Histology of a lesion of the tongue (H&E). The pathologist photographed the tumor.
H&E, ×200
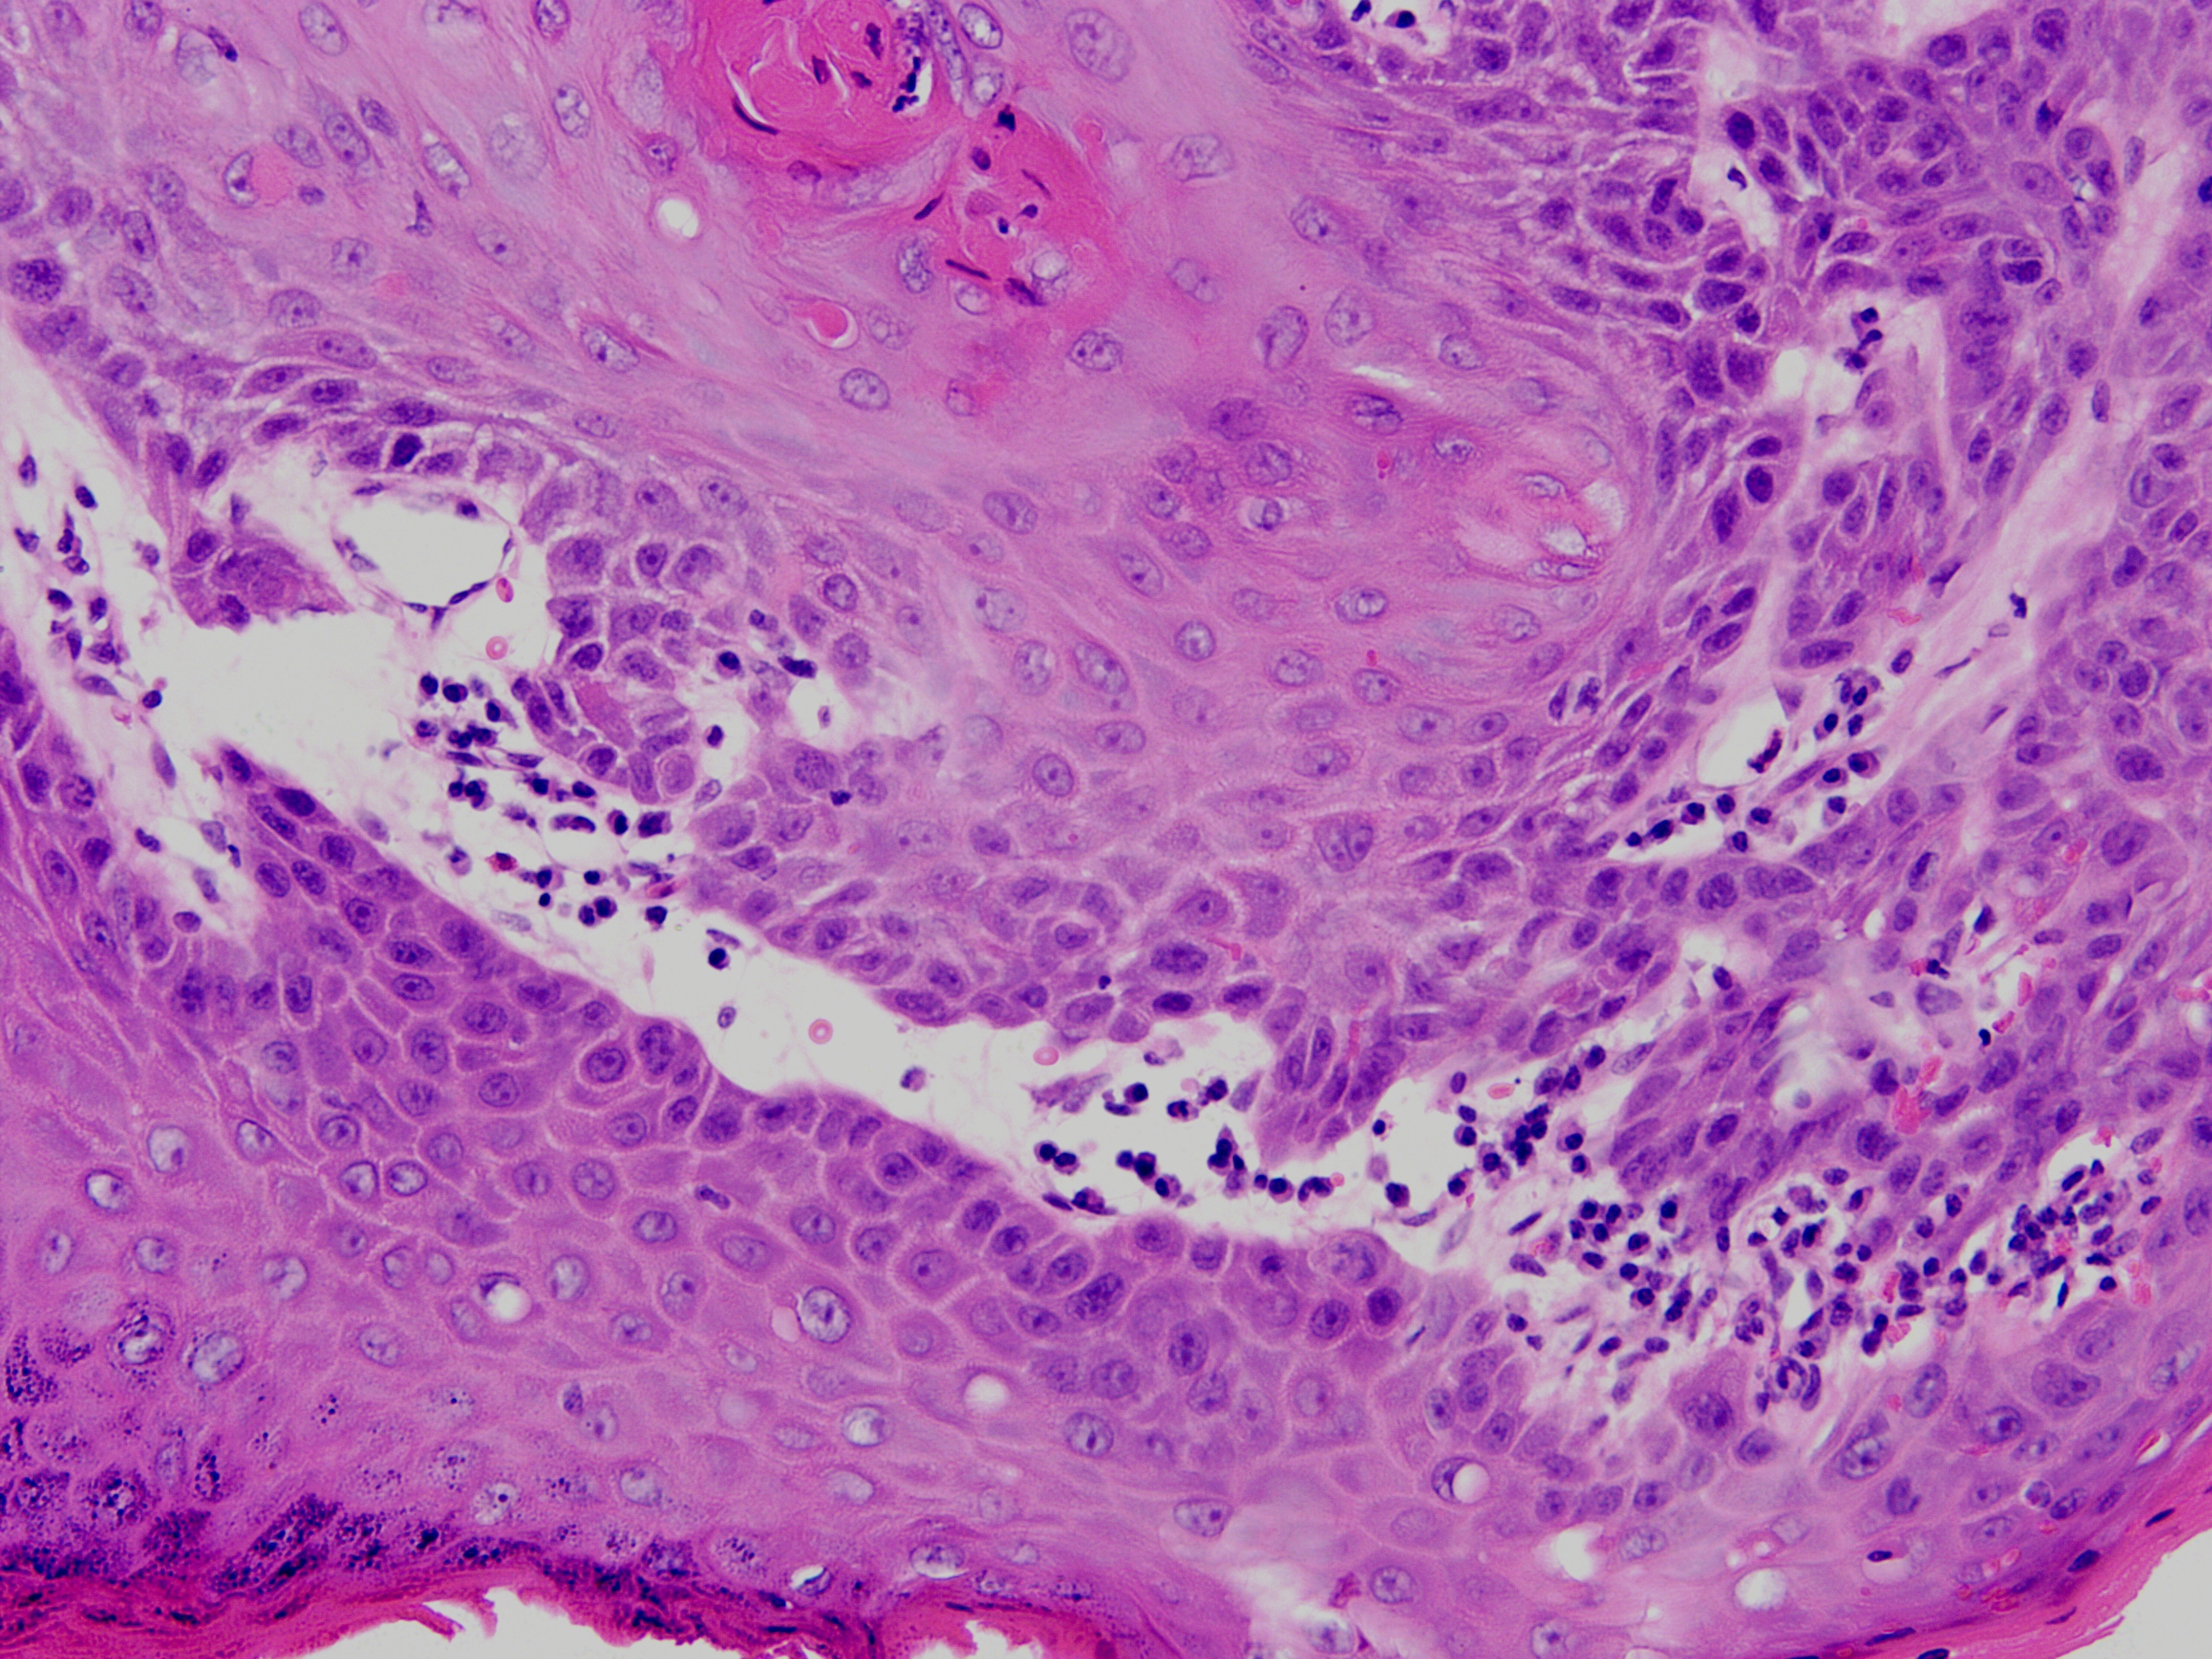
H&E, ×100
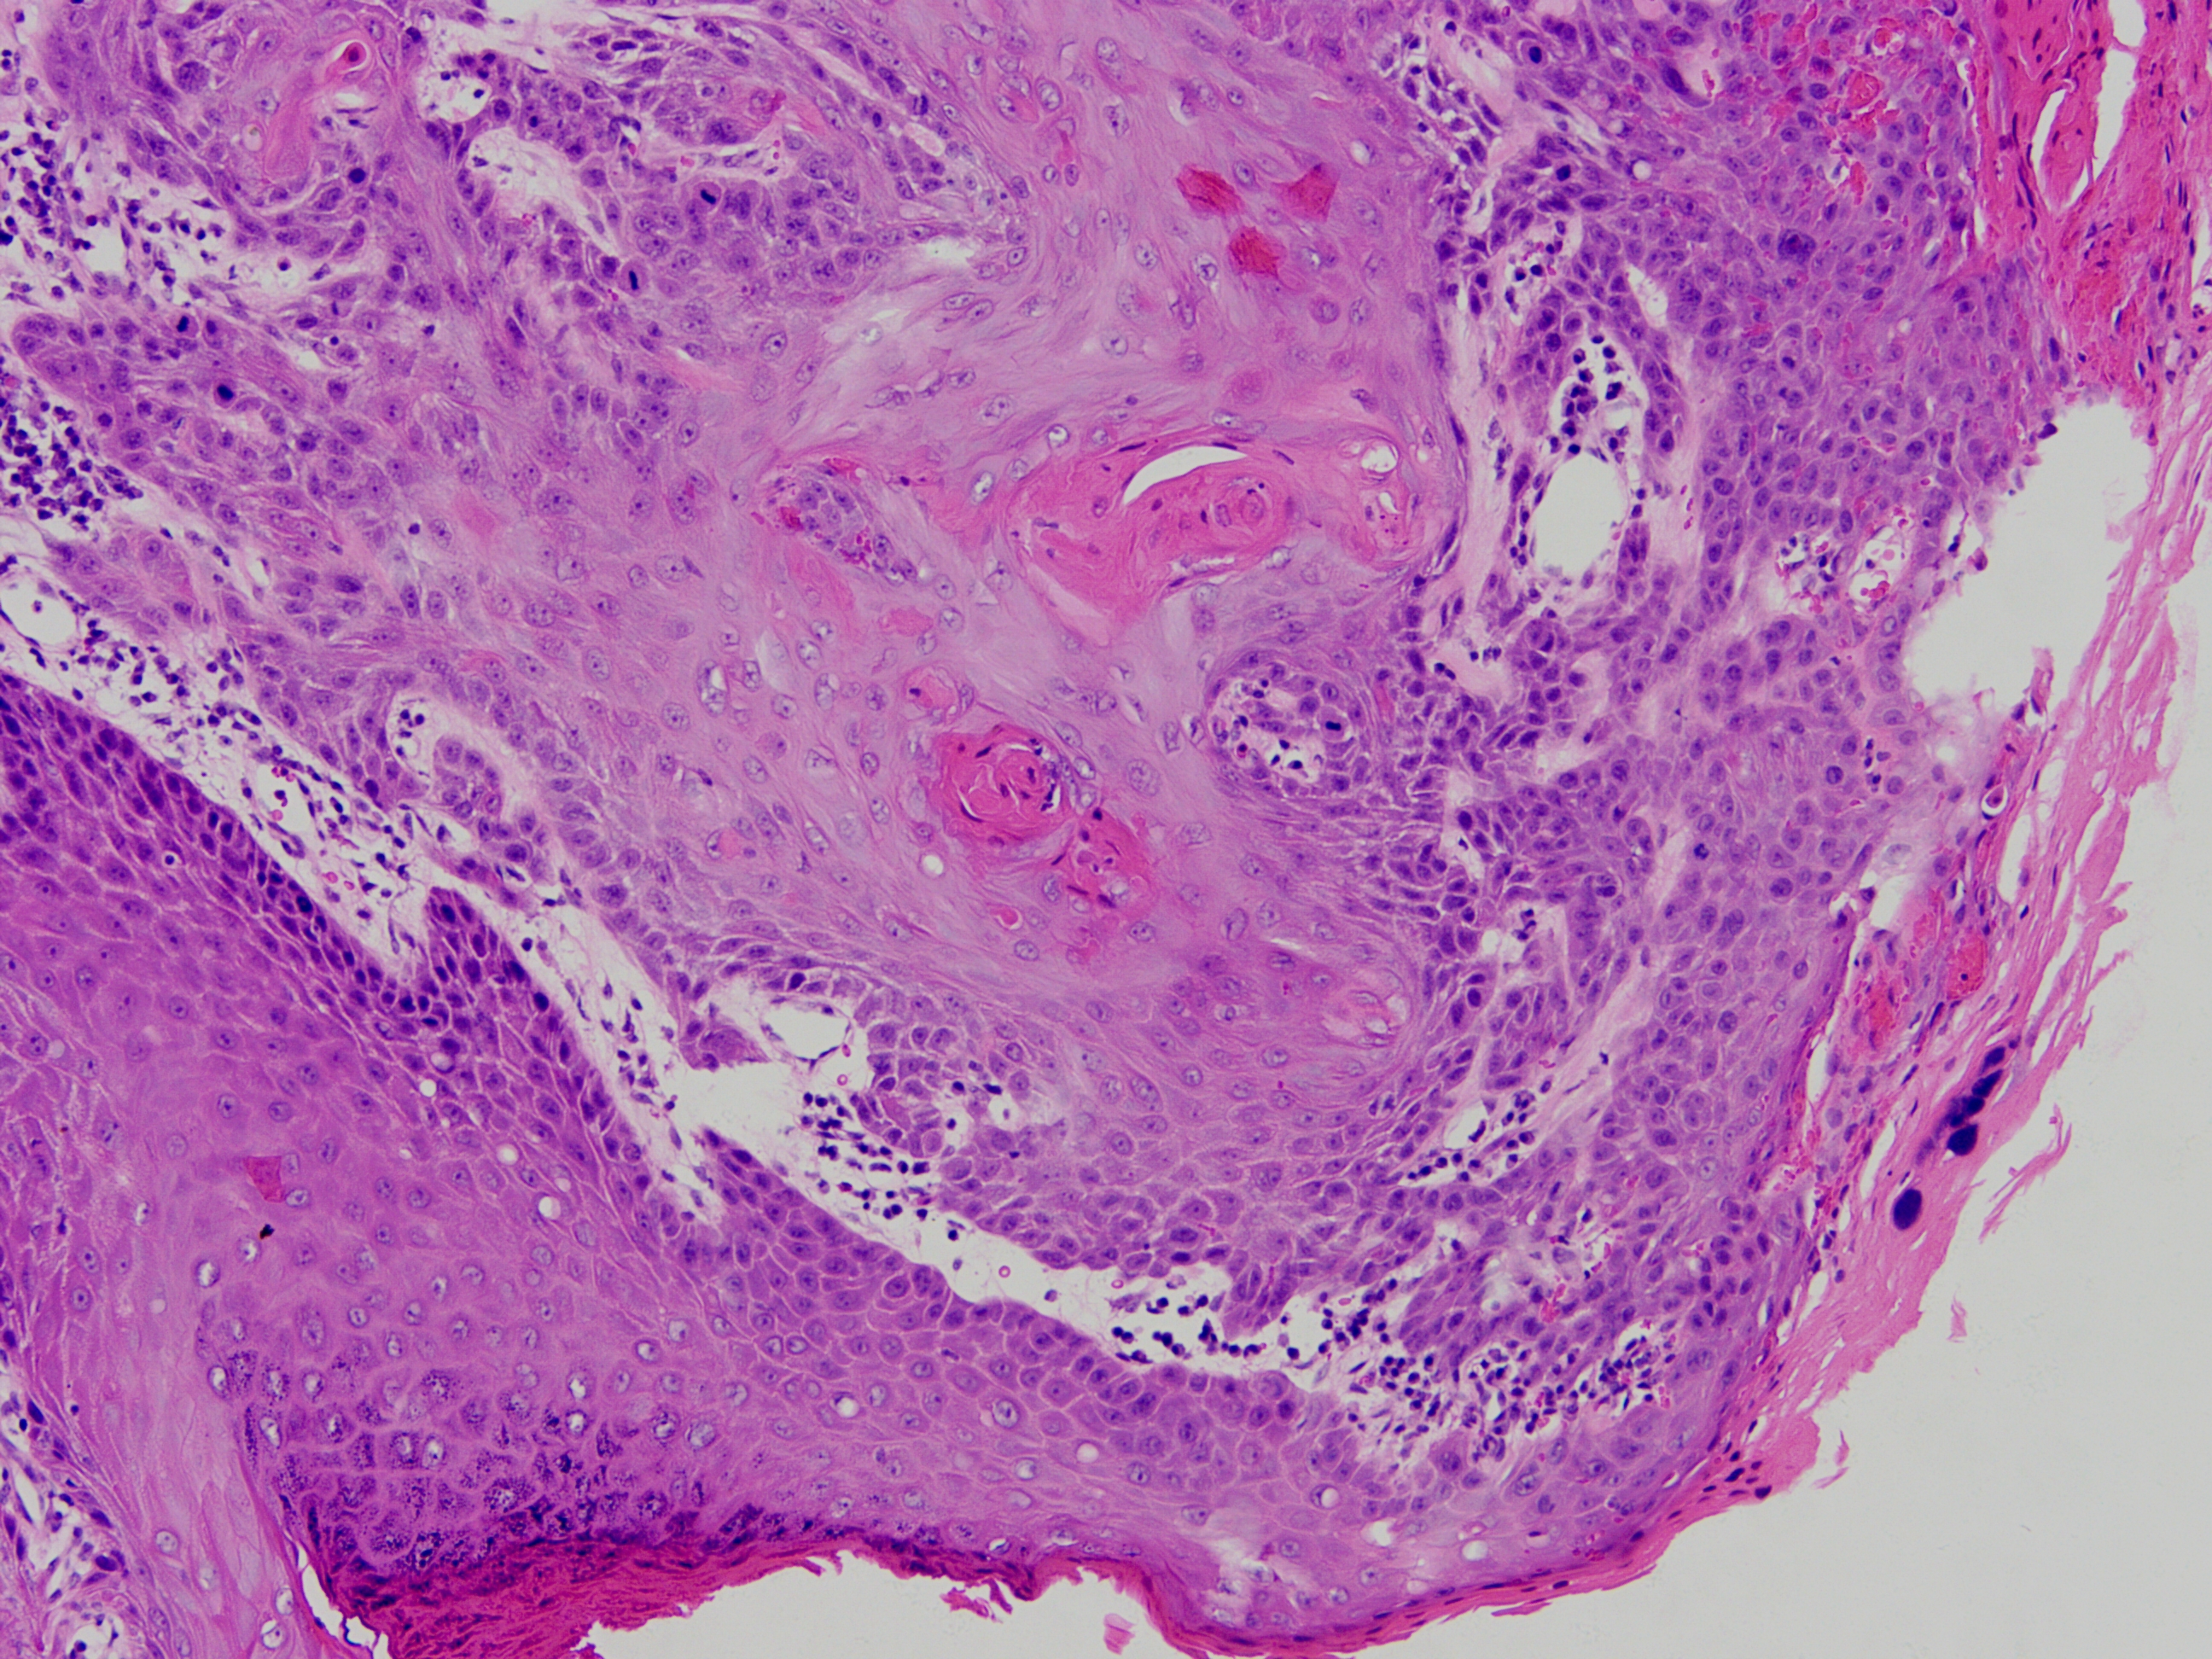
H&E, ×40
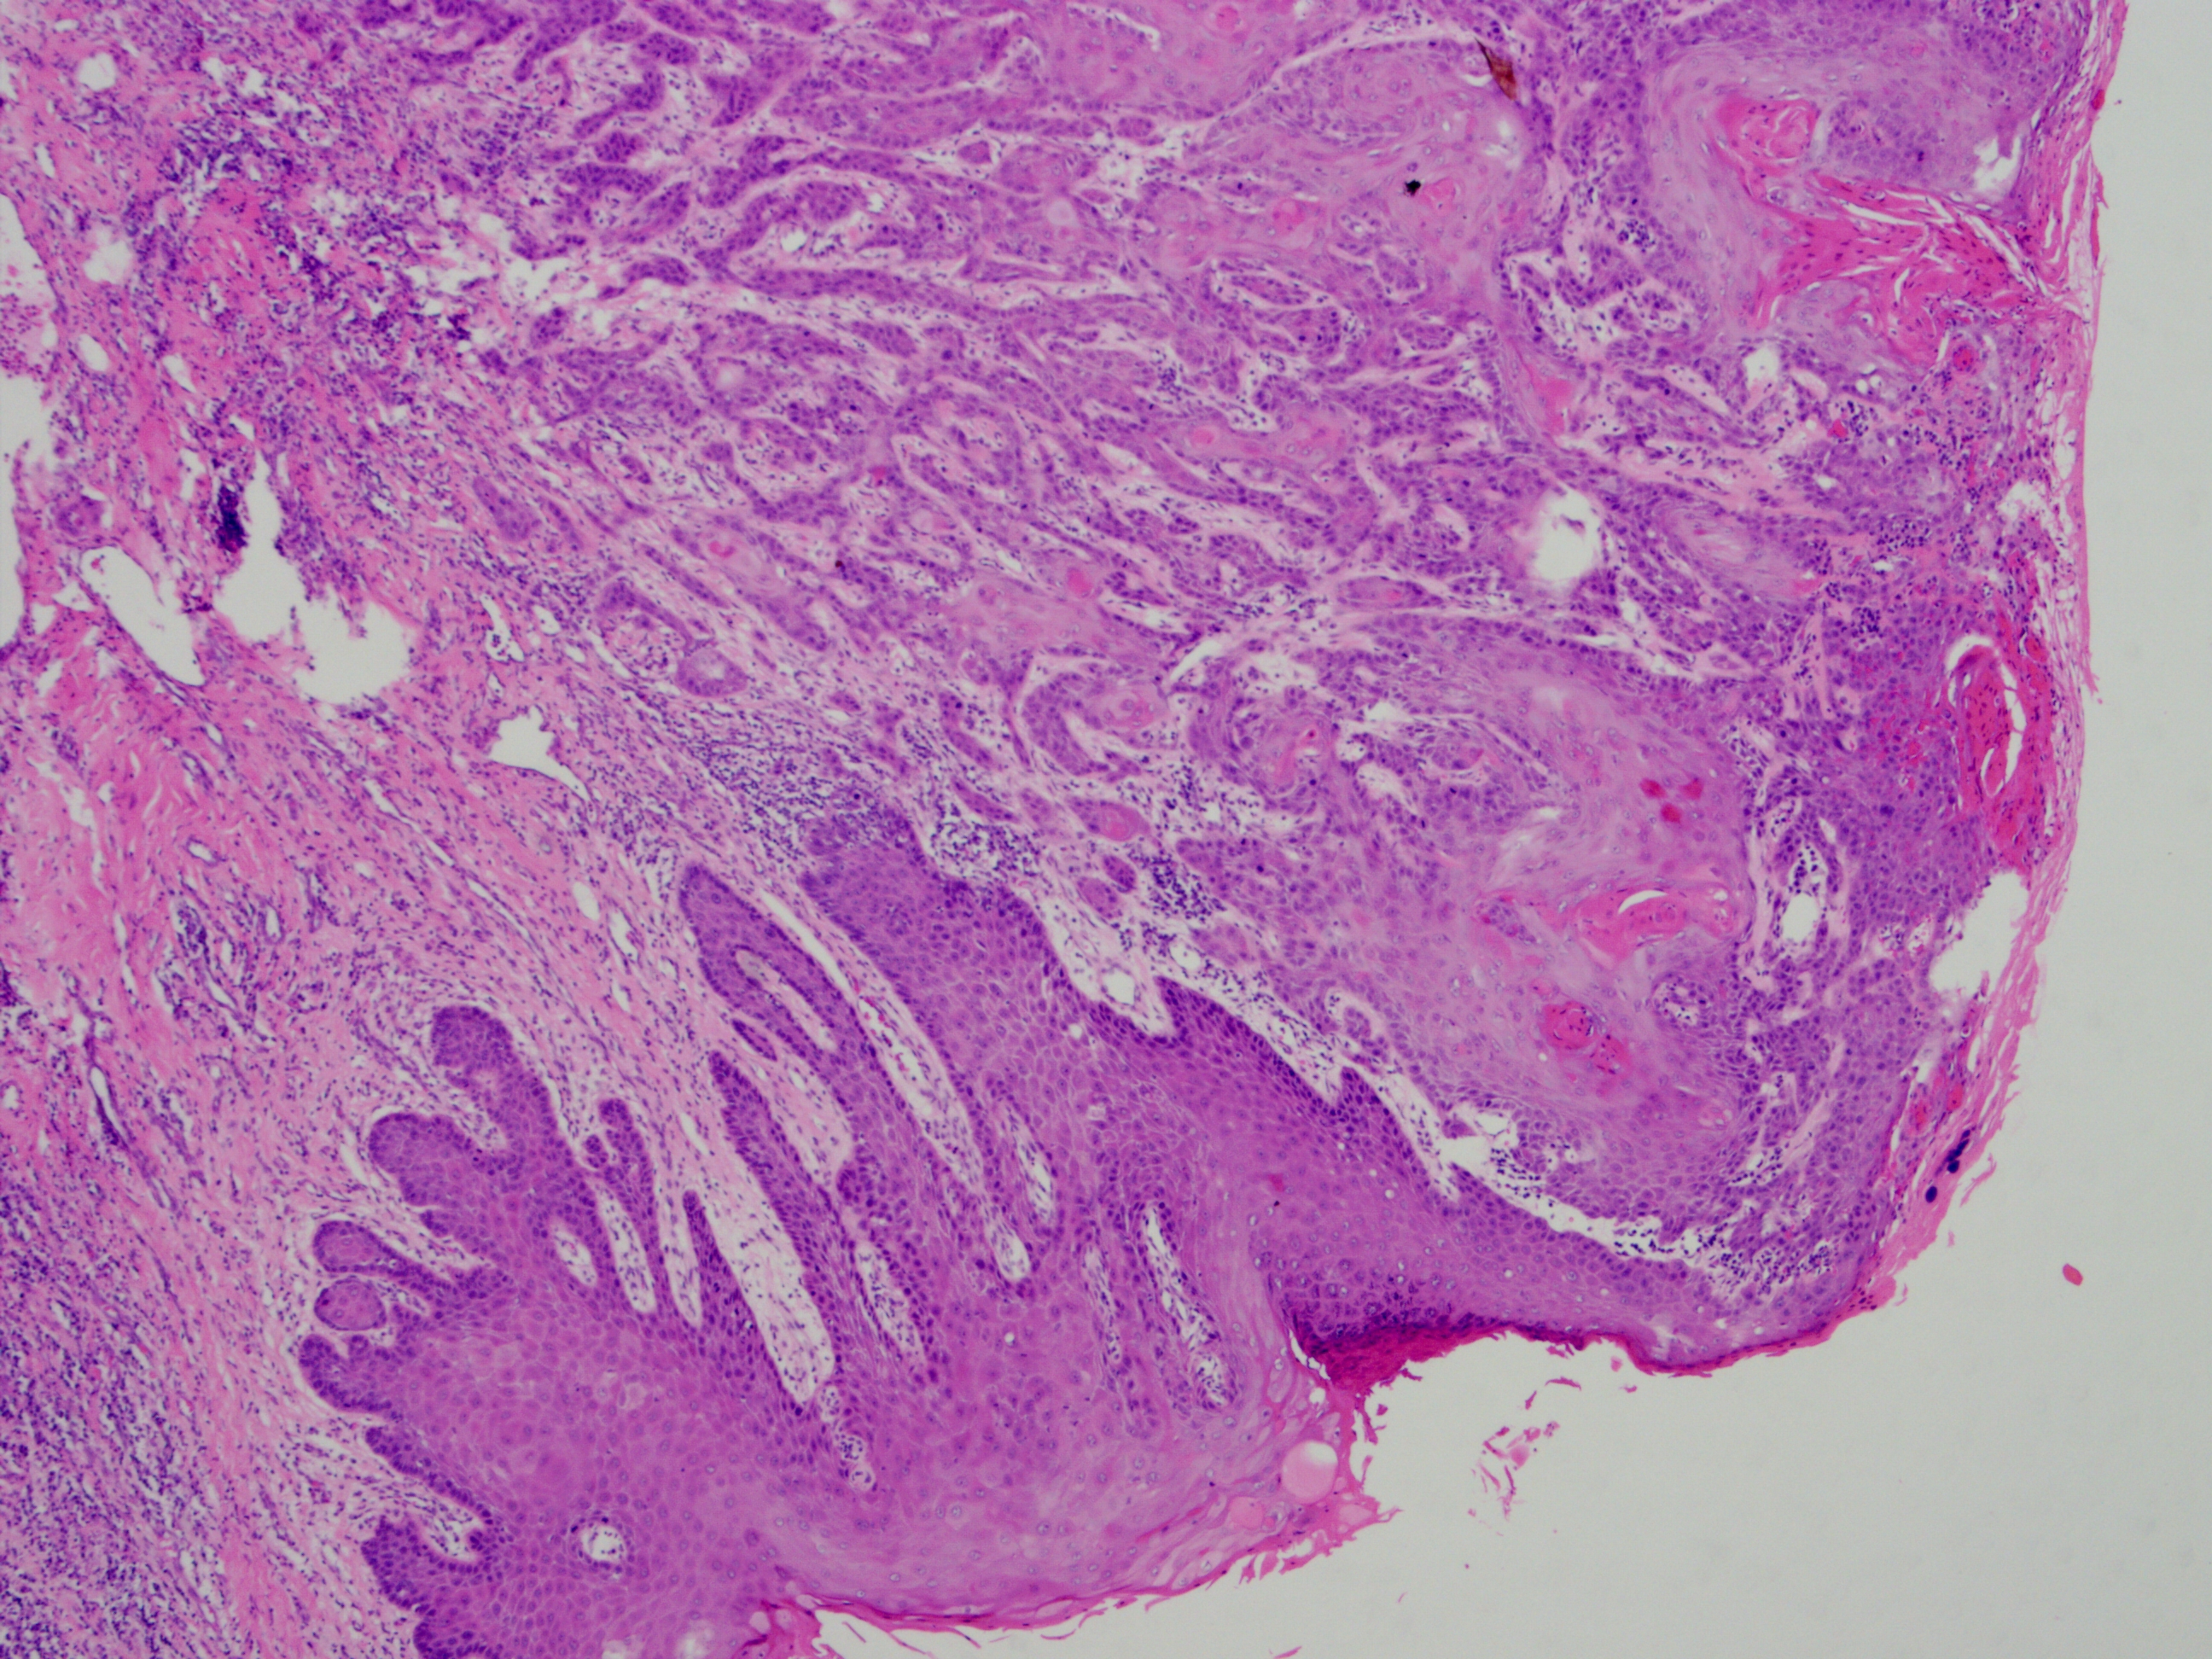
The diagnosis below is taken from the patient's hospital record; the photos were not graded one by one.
The tumor was diagnosed as moderately differentiated squamous cell carcinoma of the tongue.